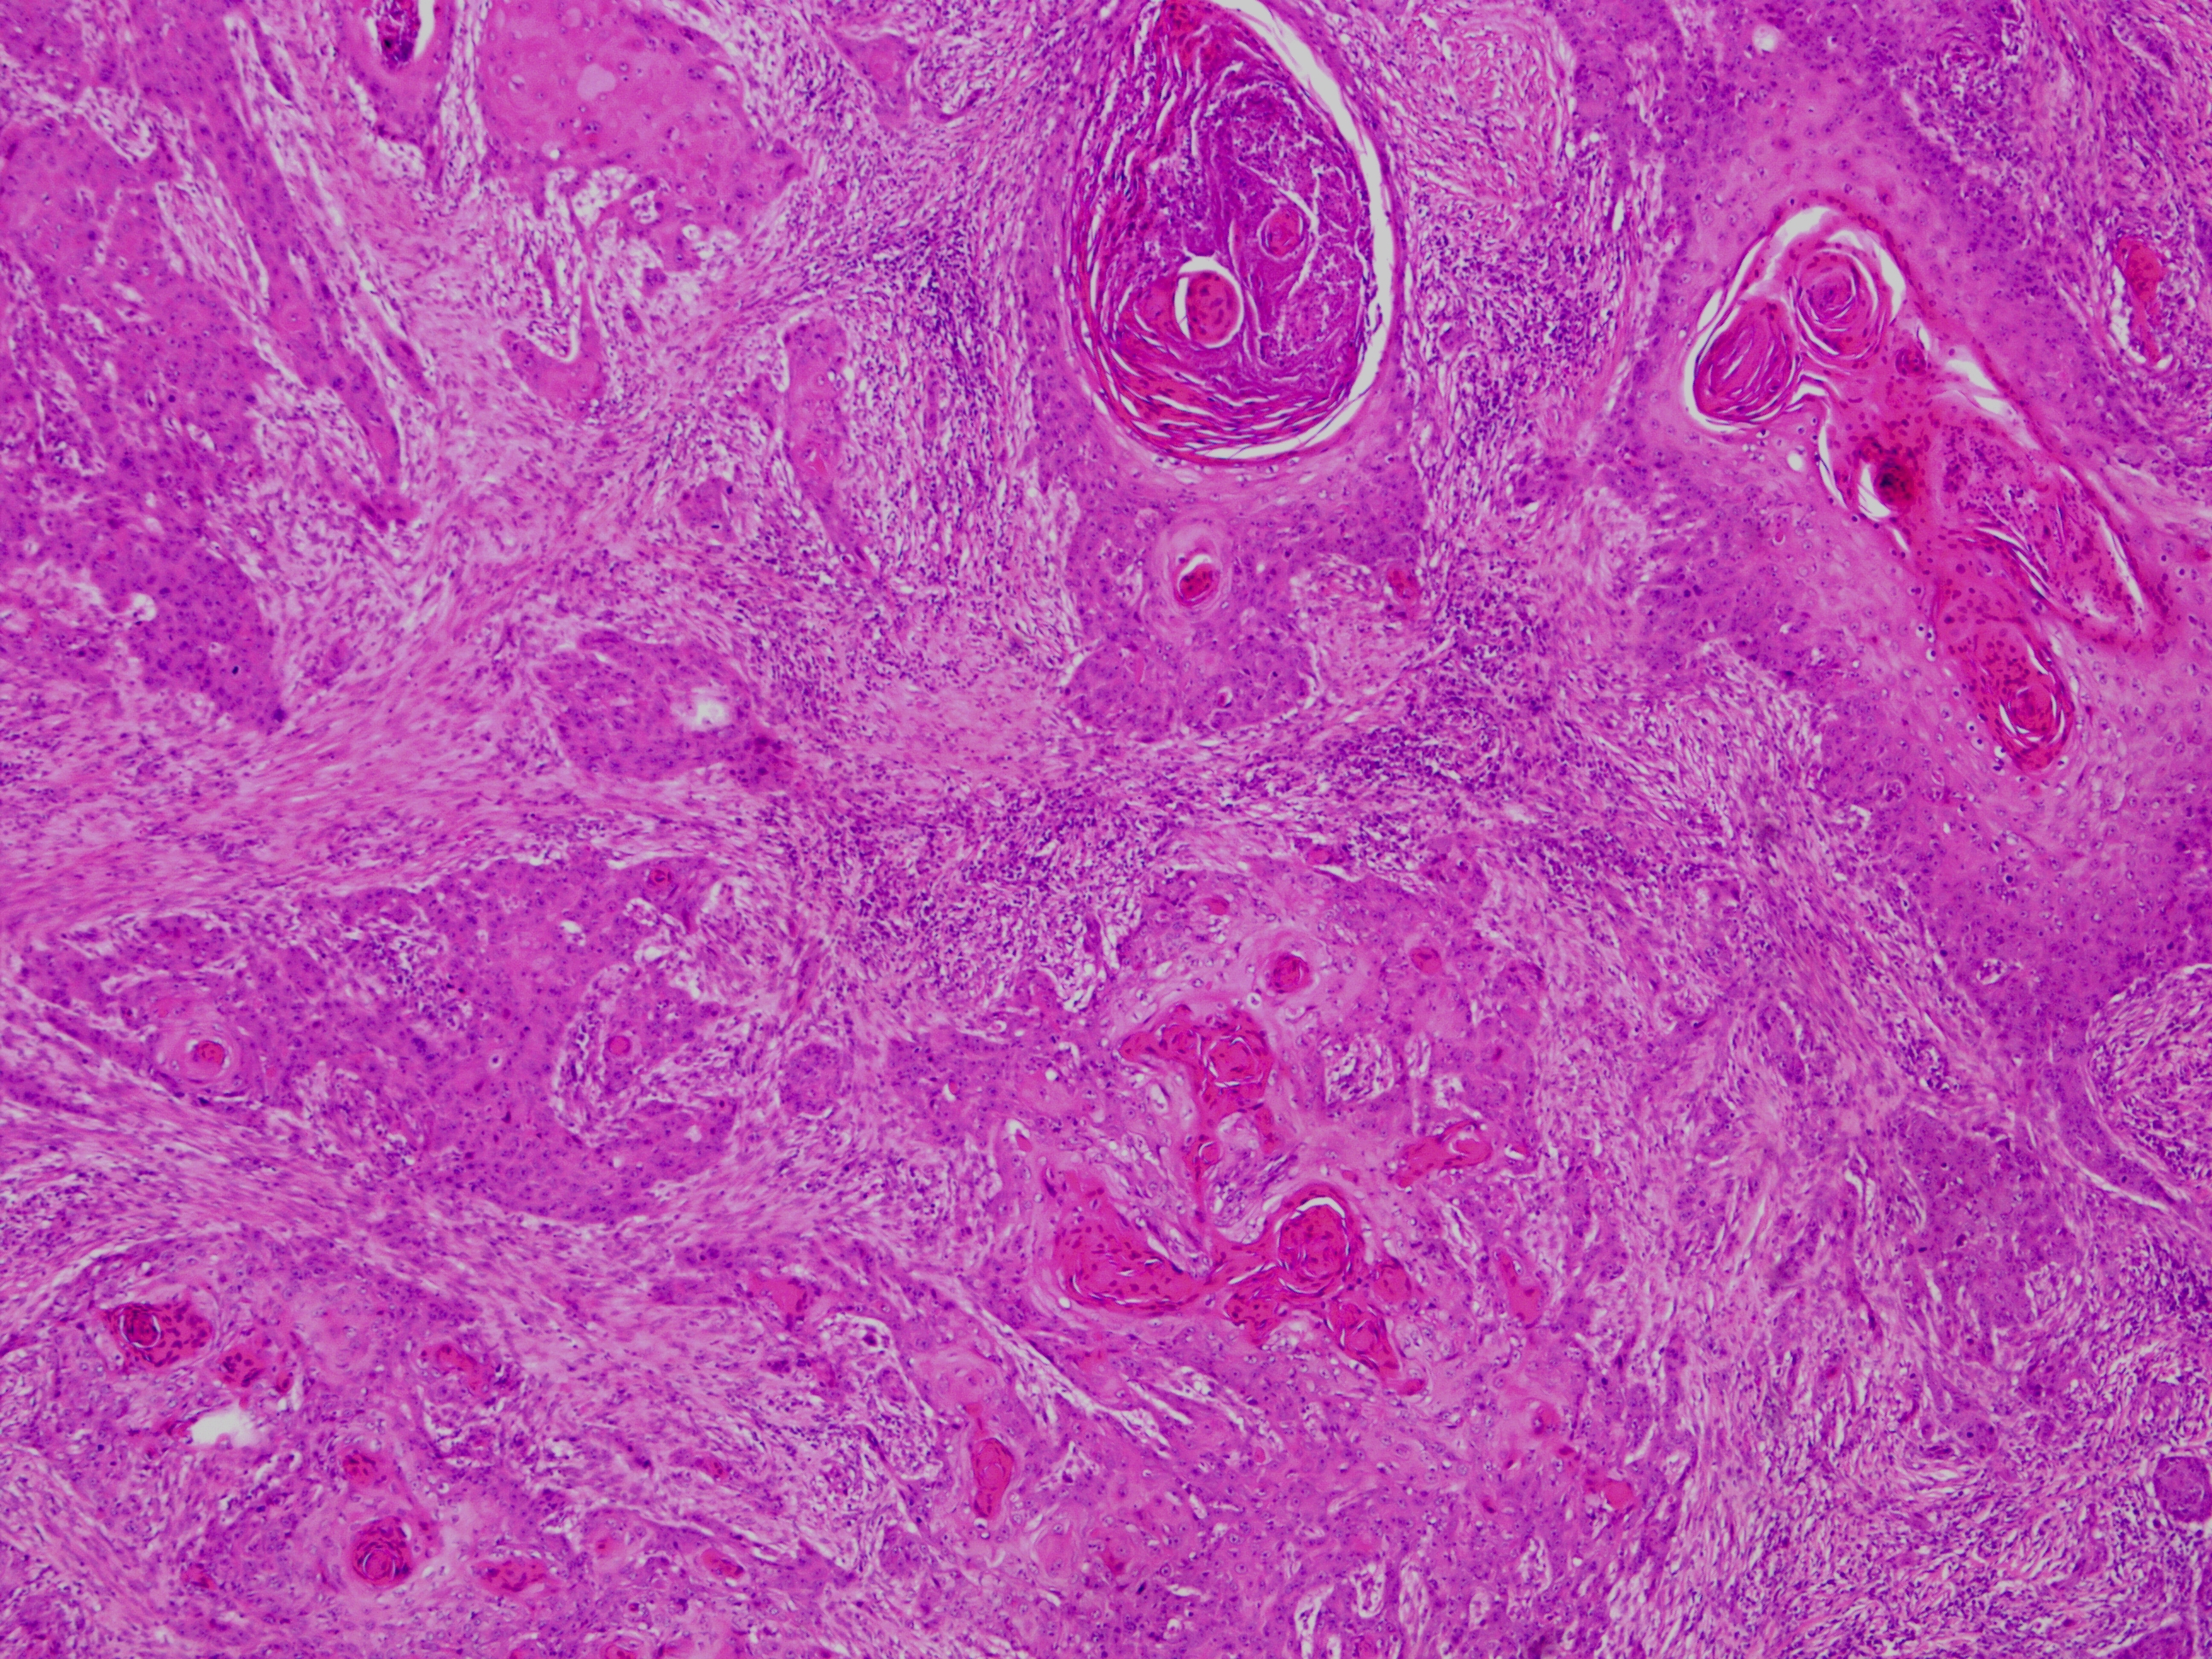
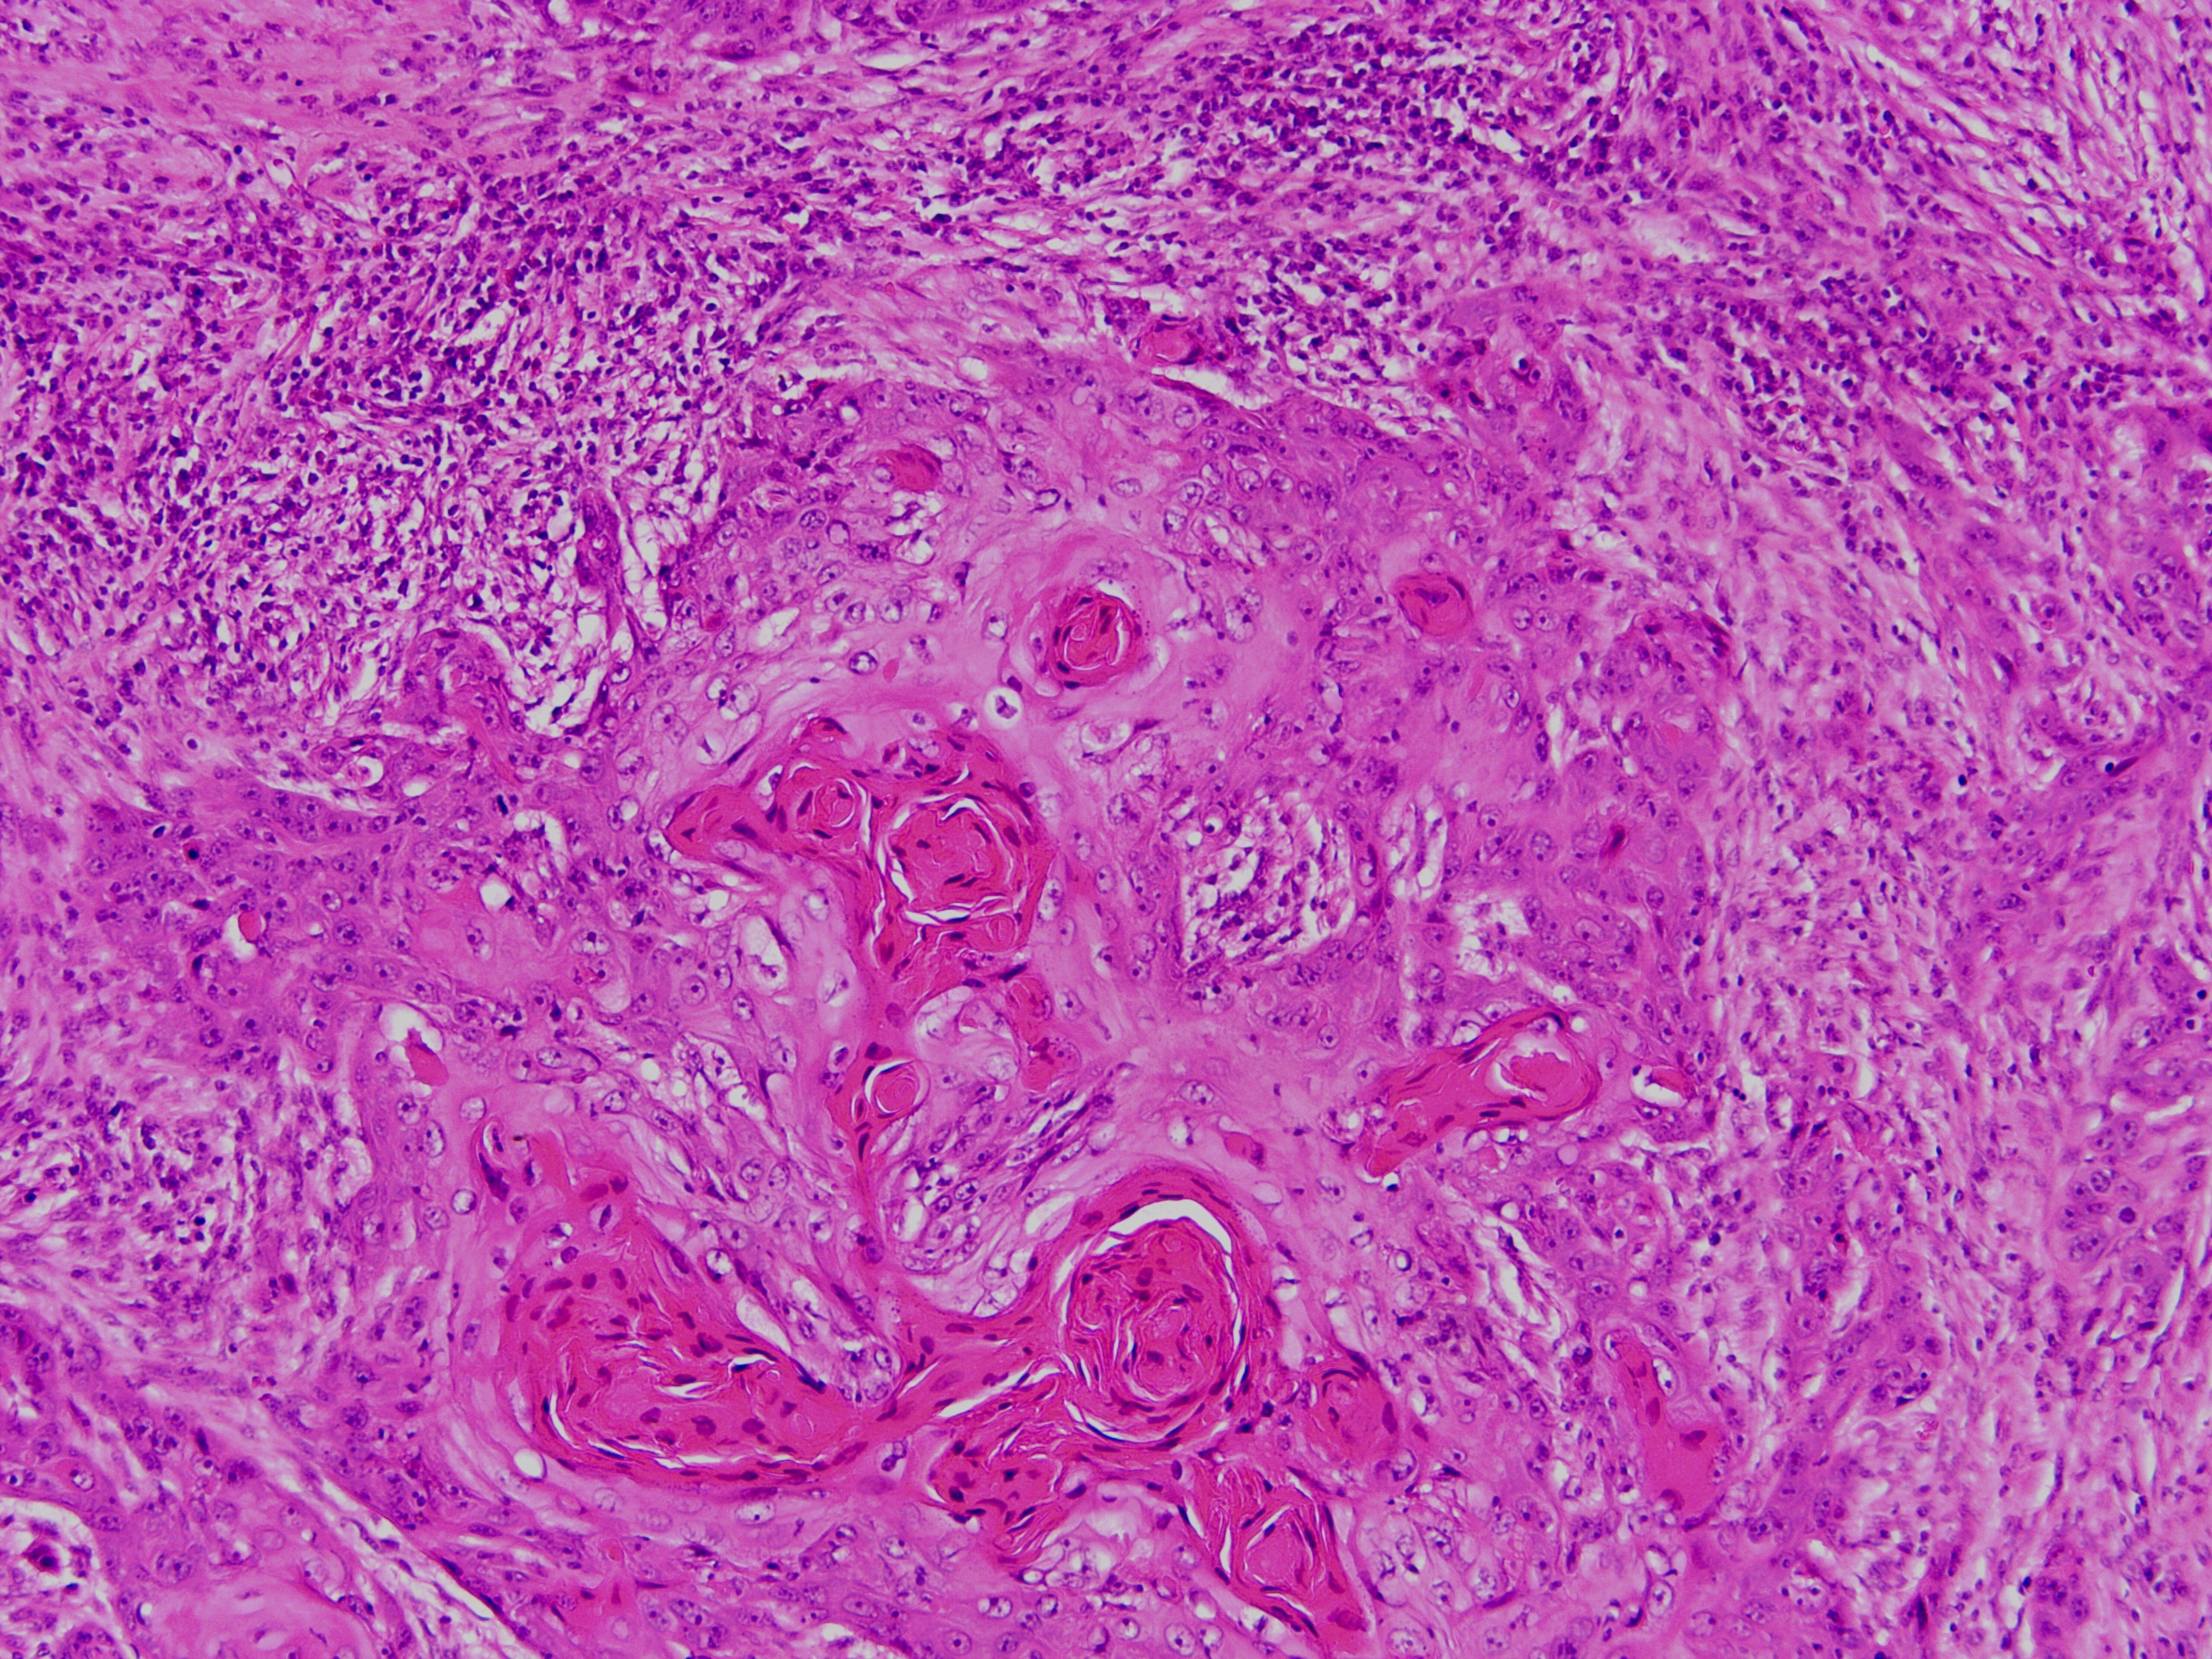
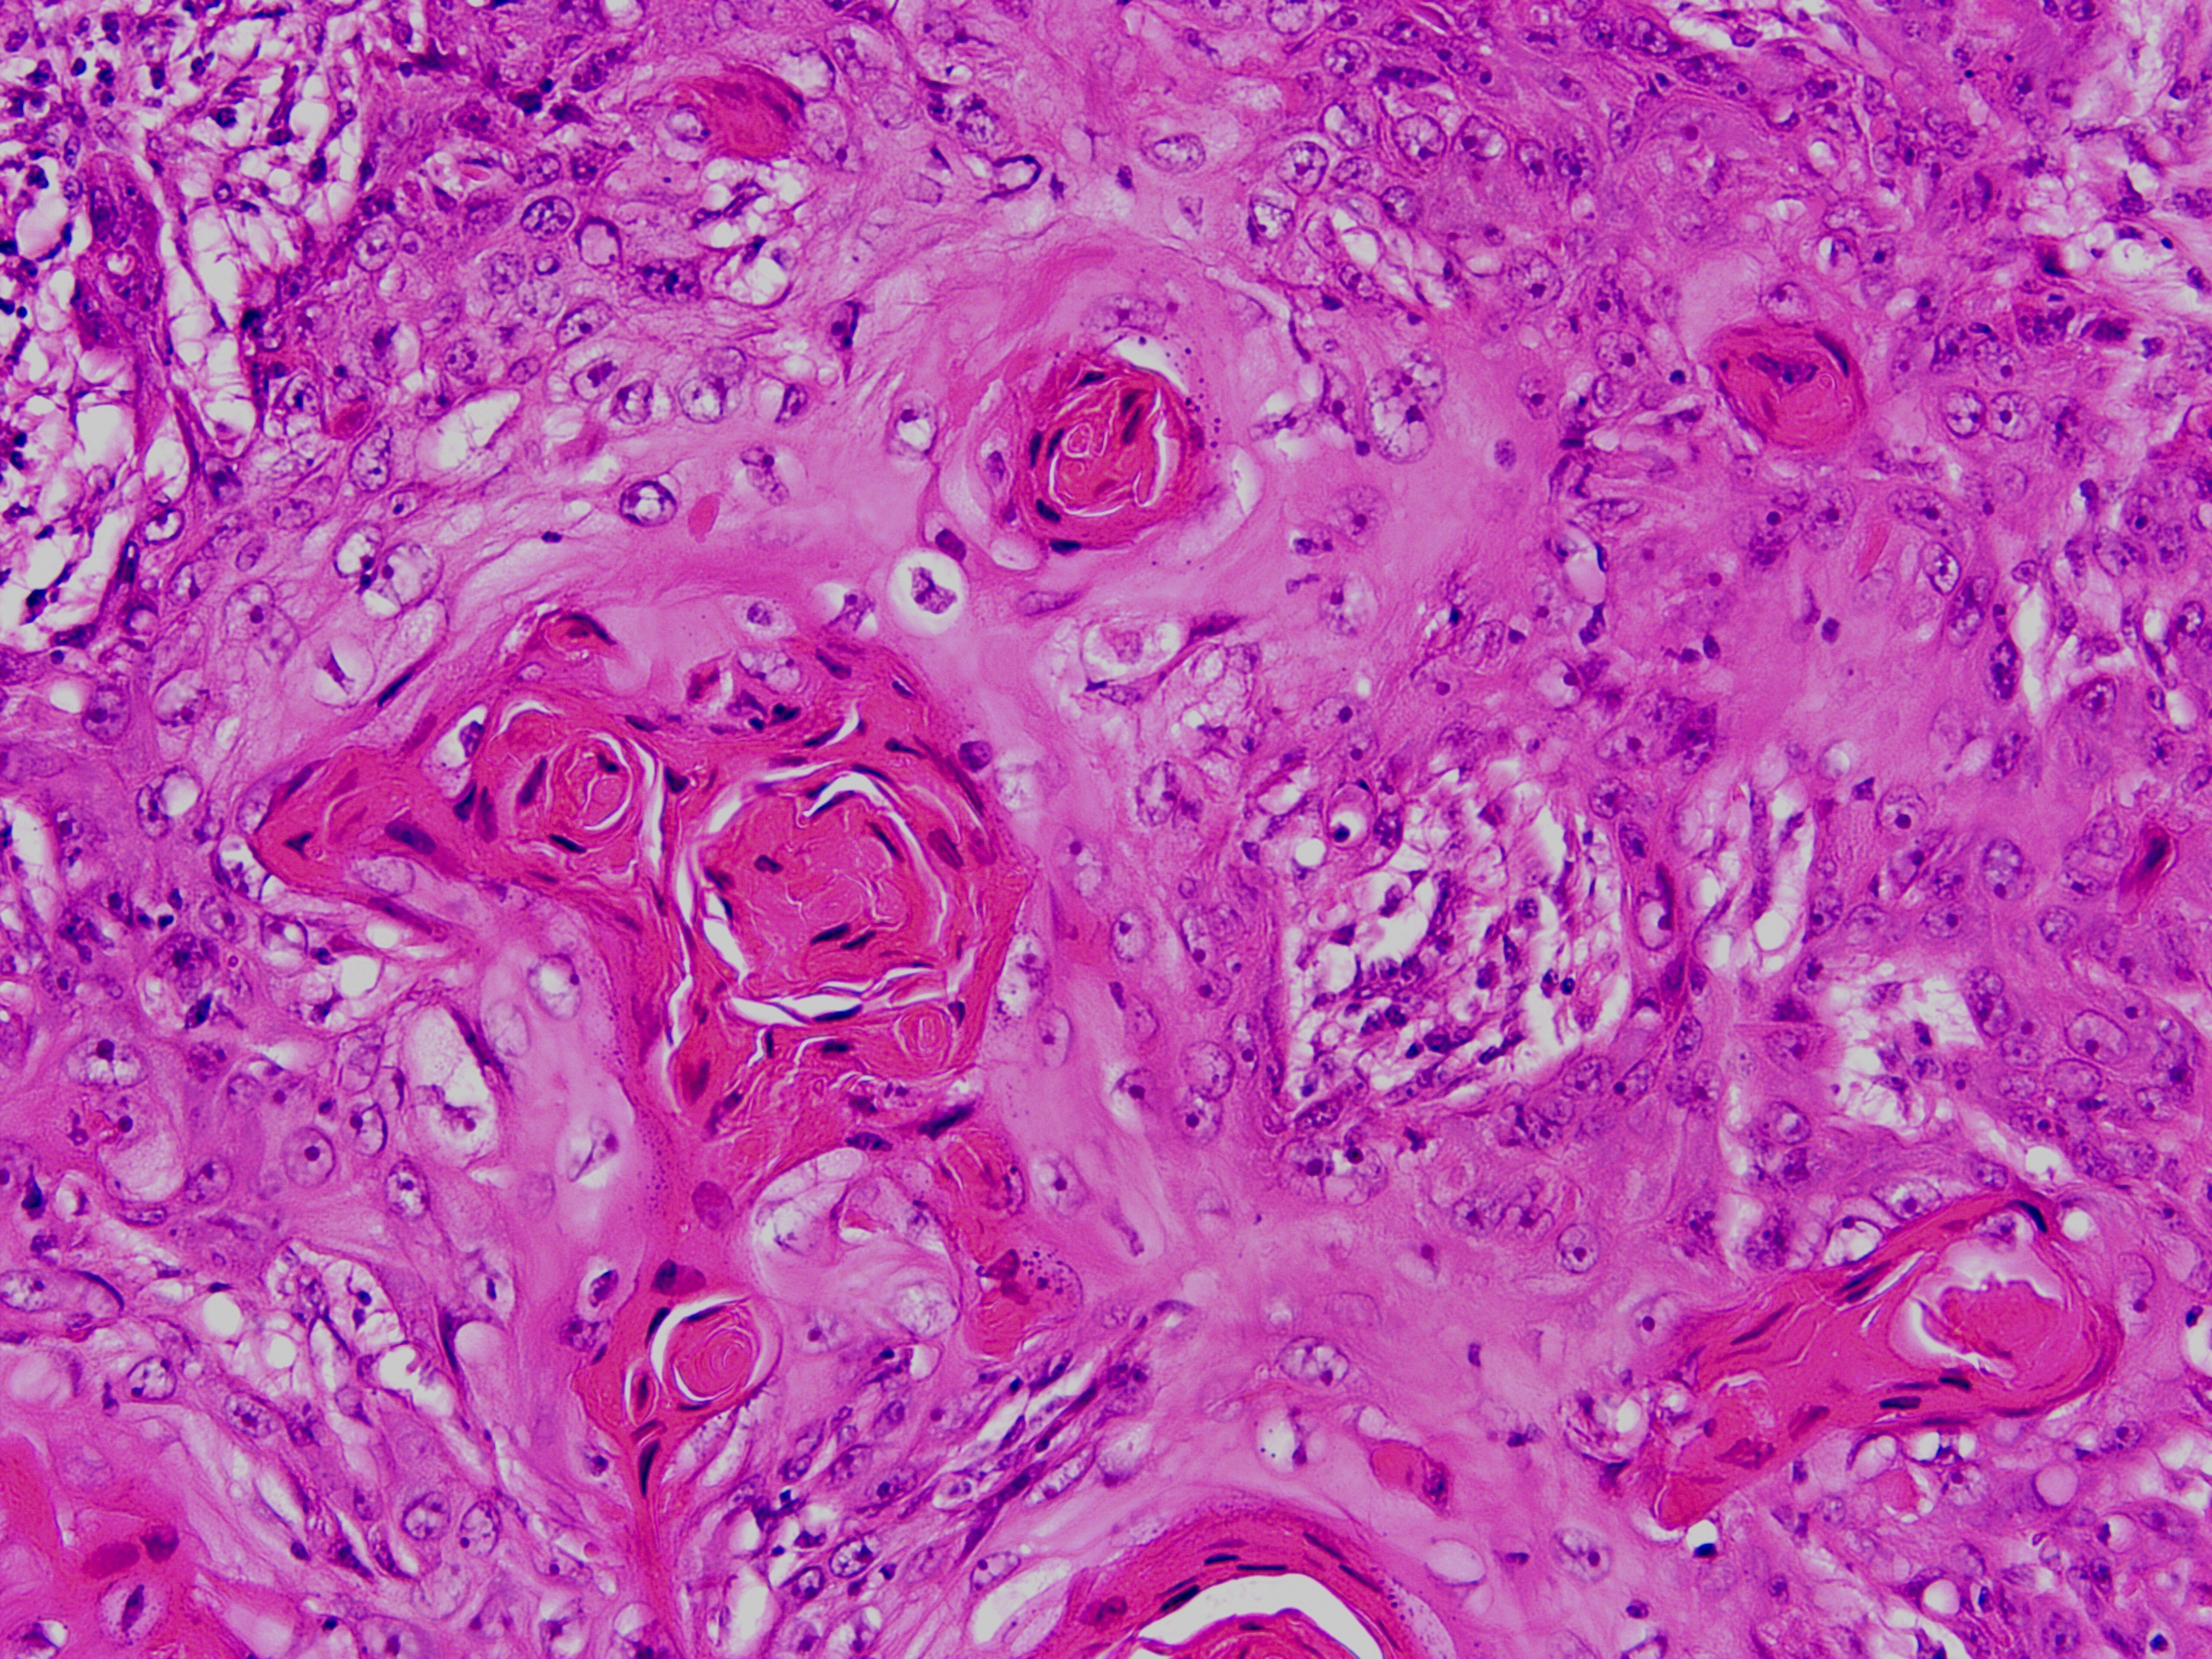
H&E-stained tissue from a patient who had surgery for a lesion of the gingiva or jaw. The photos show the tumor core at ×40, ×100 and ×200, in that order.
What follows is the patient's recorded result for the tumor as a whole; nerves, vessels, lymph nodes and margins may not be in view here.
Diagnosis: squamous cell carcinoma
Differentiation: well differentiated
Perineural invasion: yes
Vascular invasion: none recorded
Regional lymph node metastasis: none recorded
Surgical margin: clear of tumor